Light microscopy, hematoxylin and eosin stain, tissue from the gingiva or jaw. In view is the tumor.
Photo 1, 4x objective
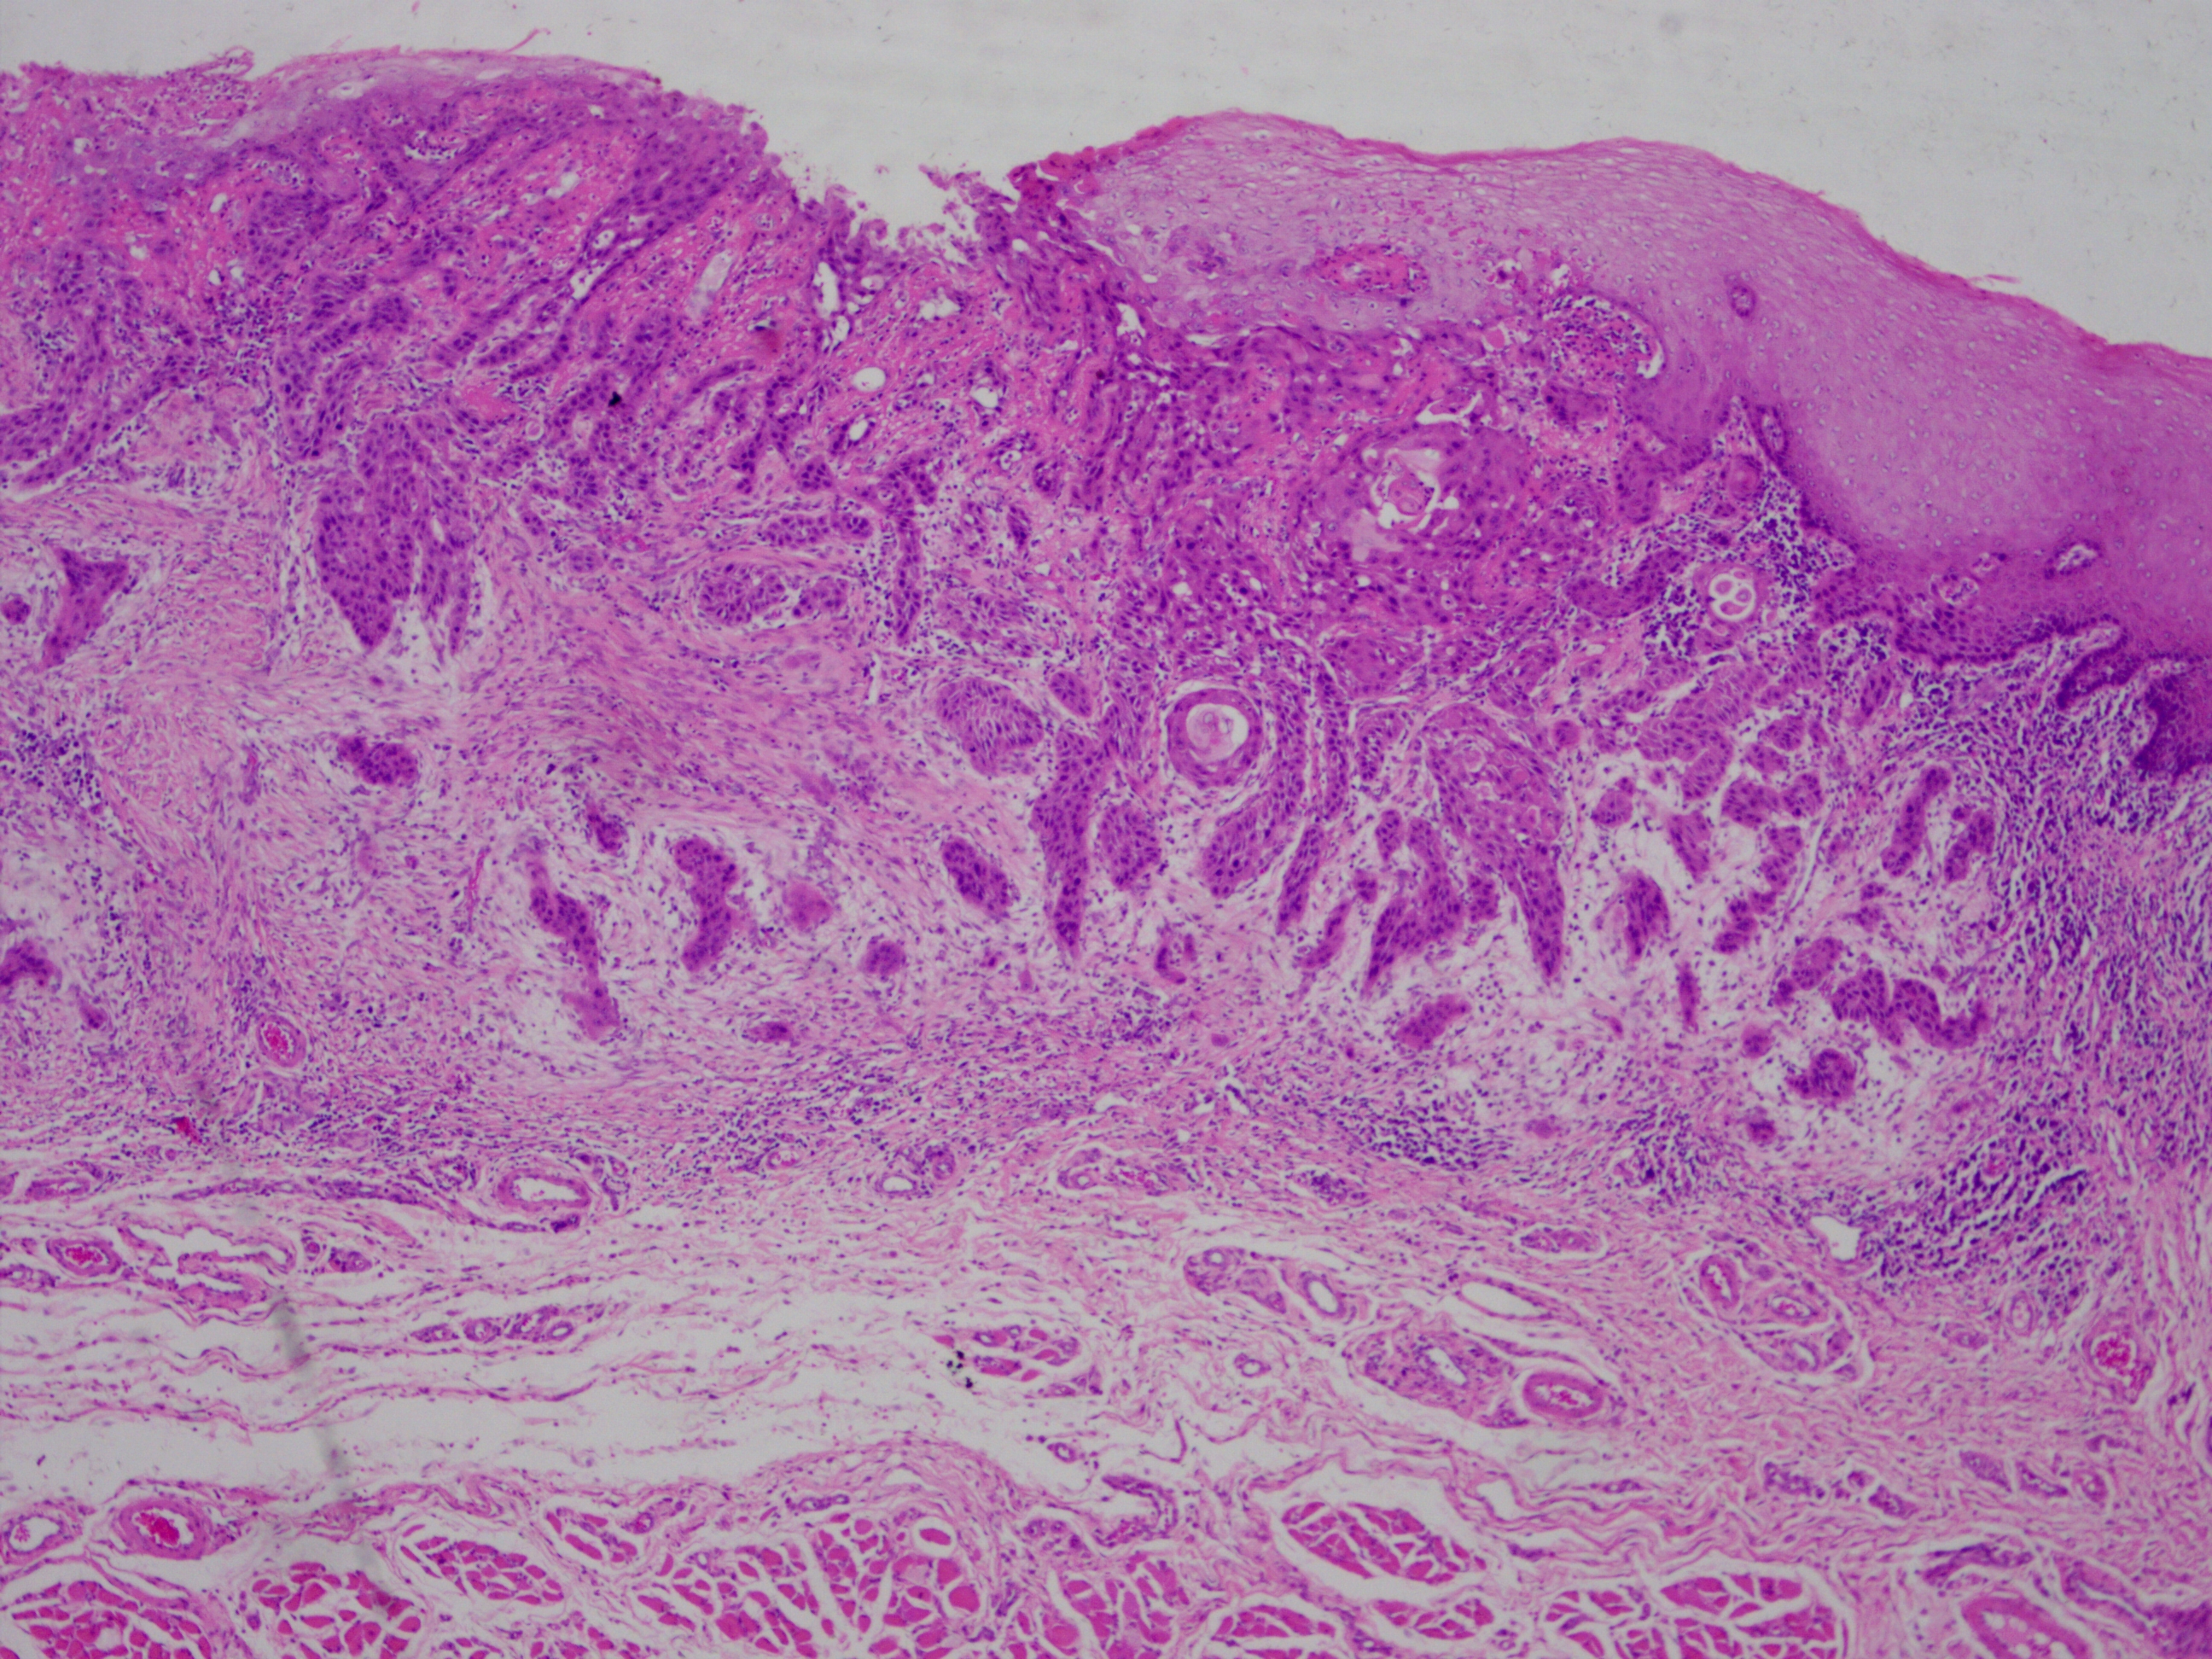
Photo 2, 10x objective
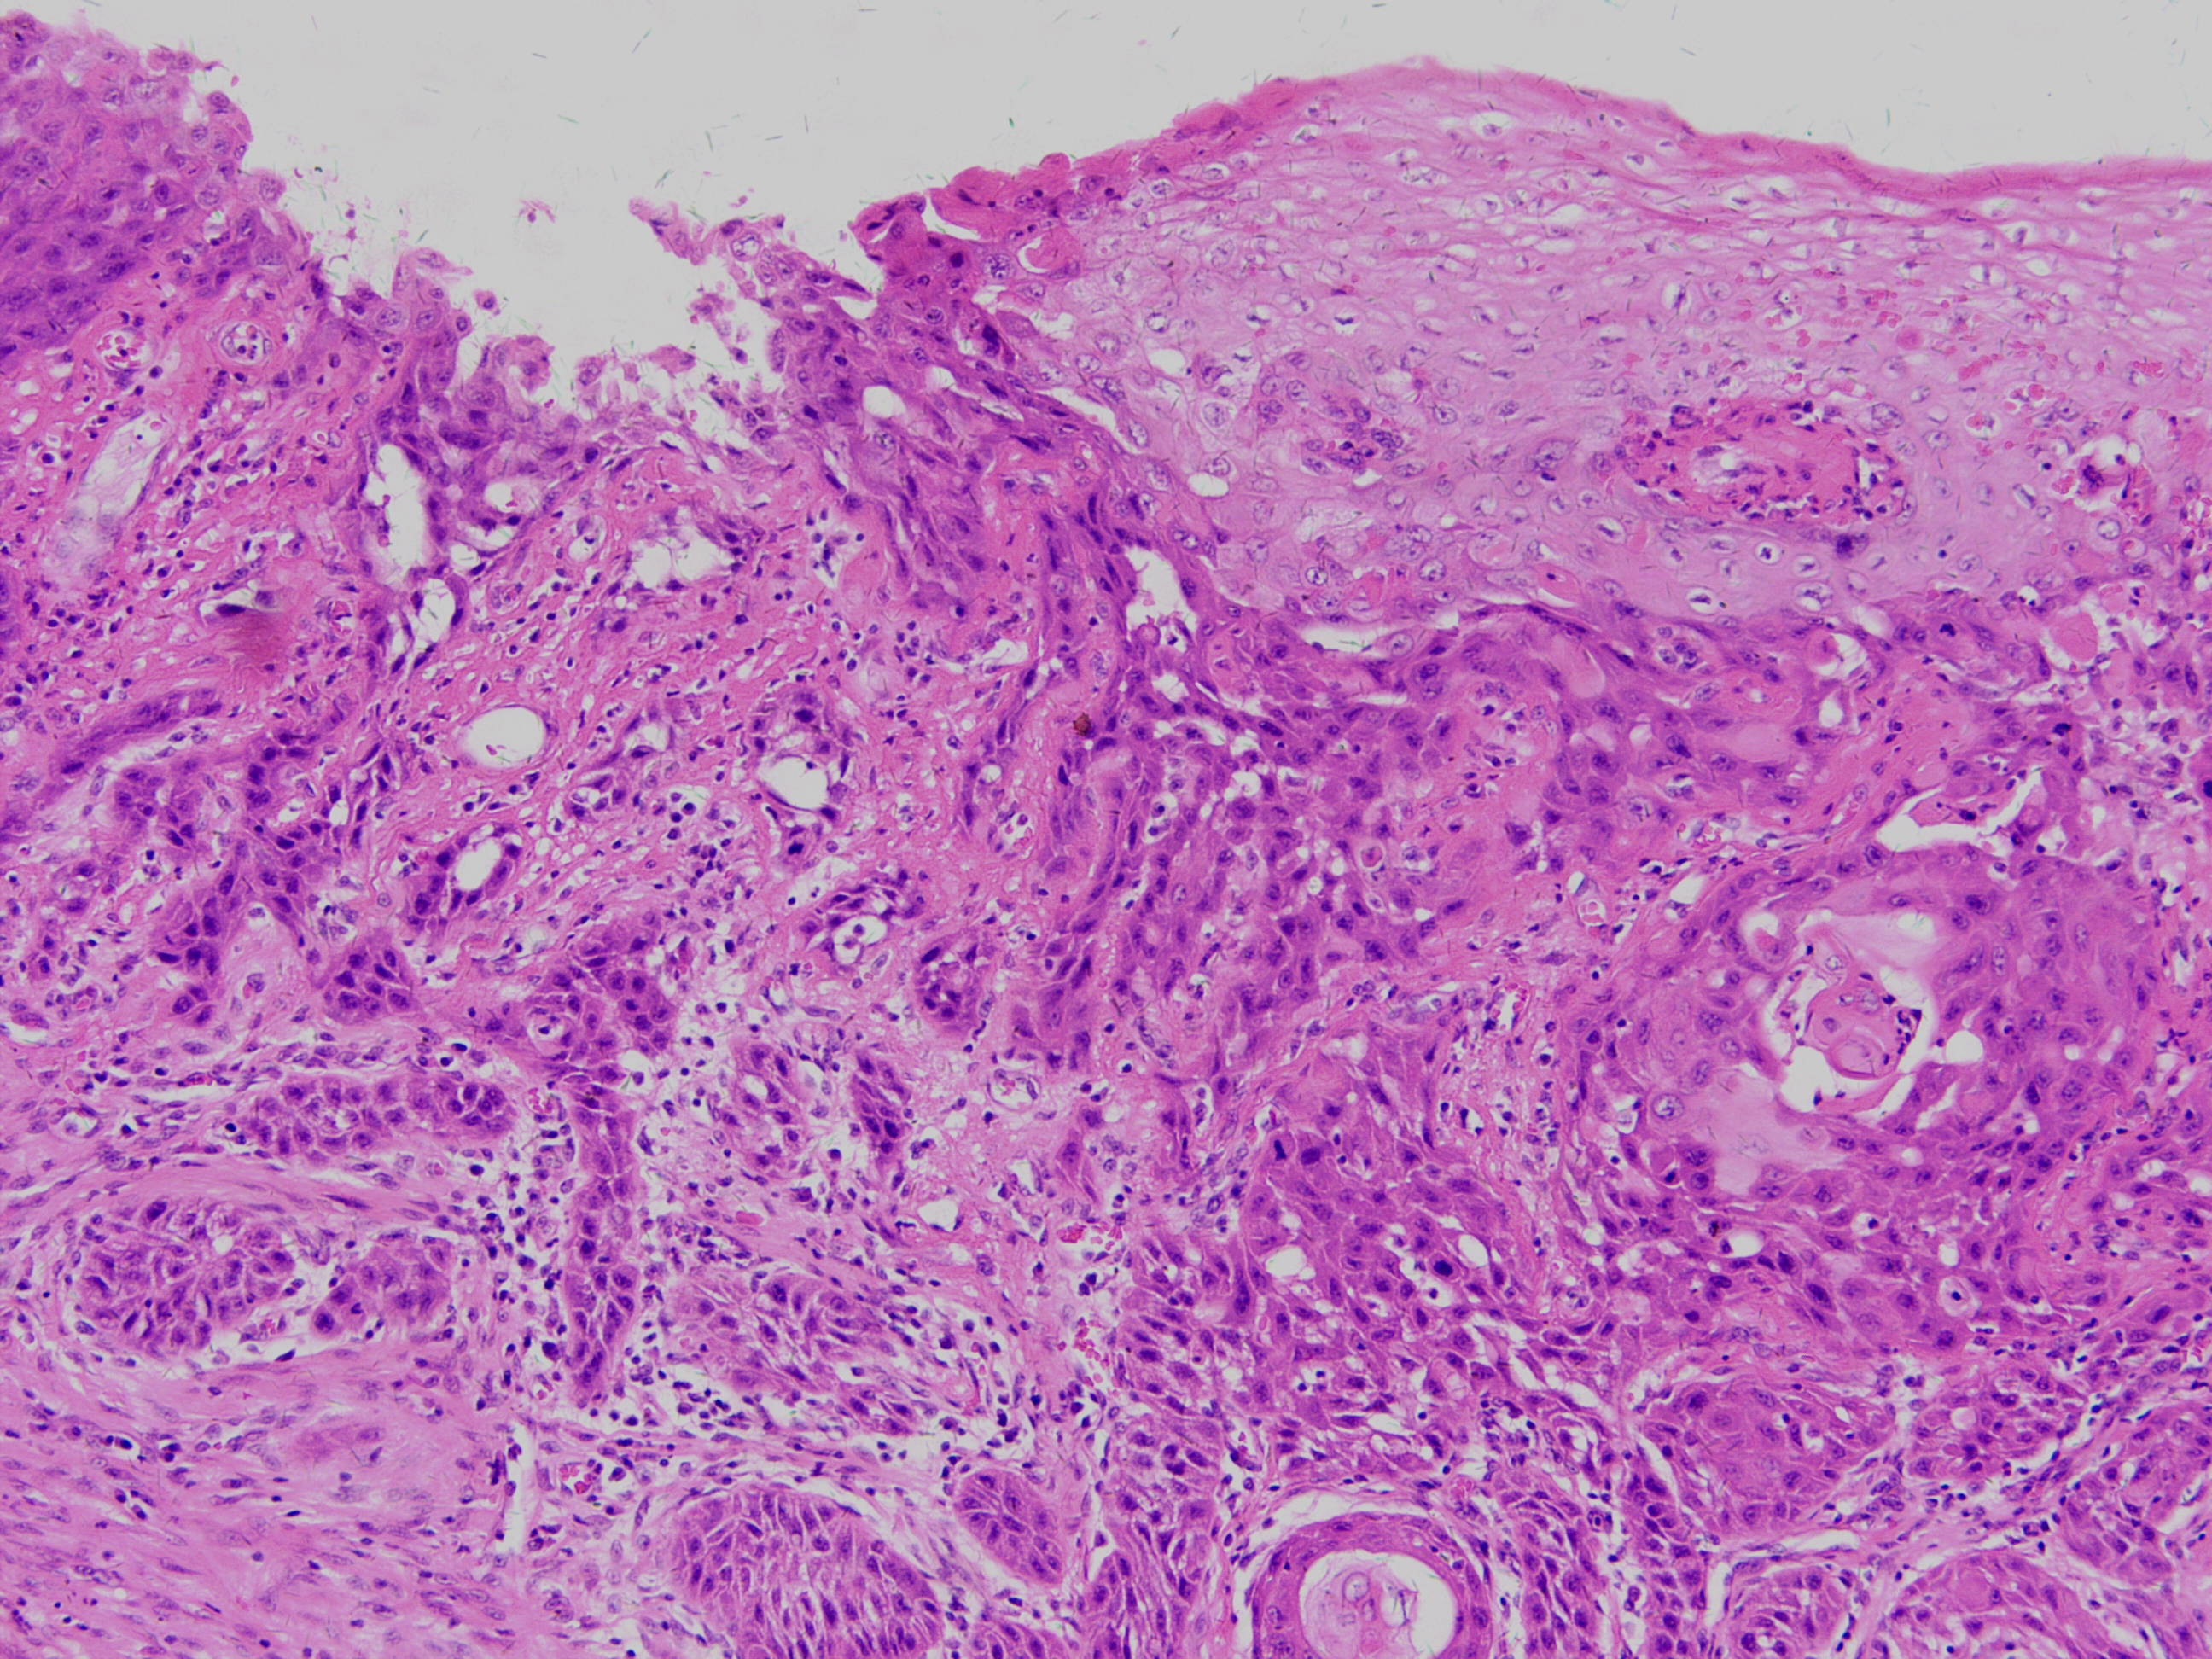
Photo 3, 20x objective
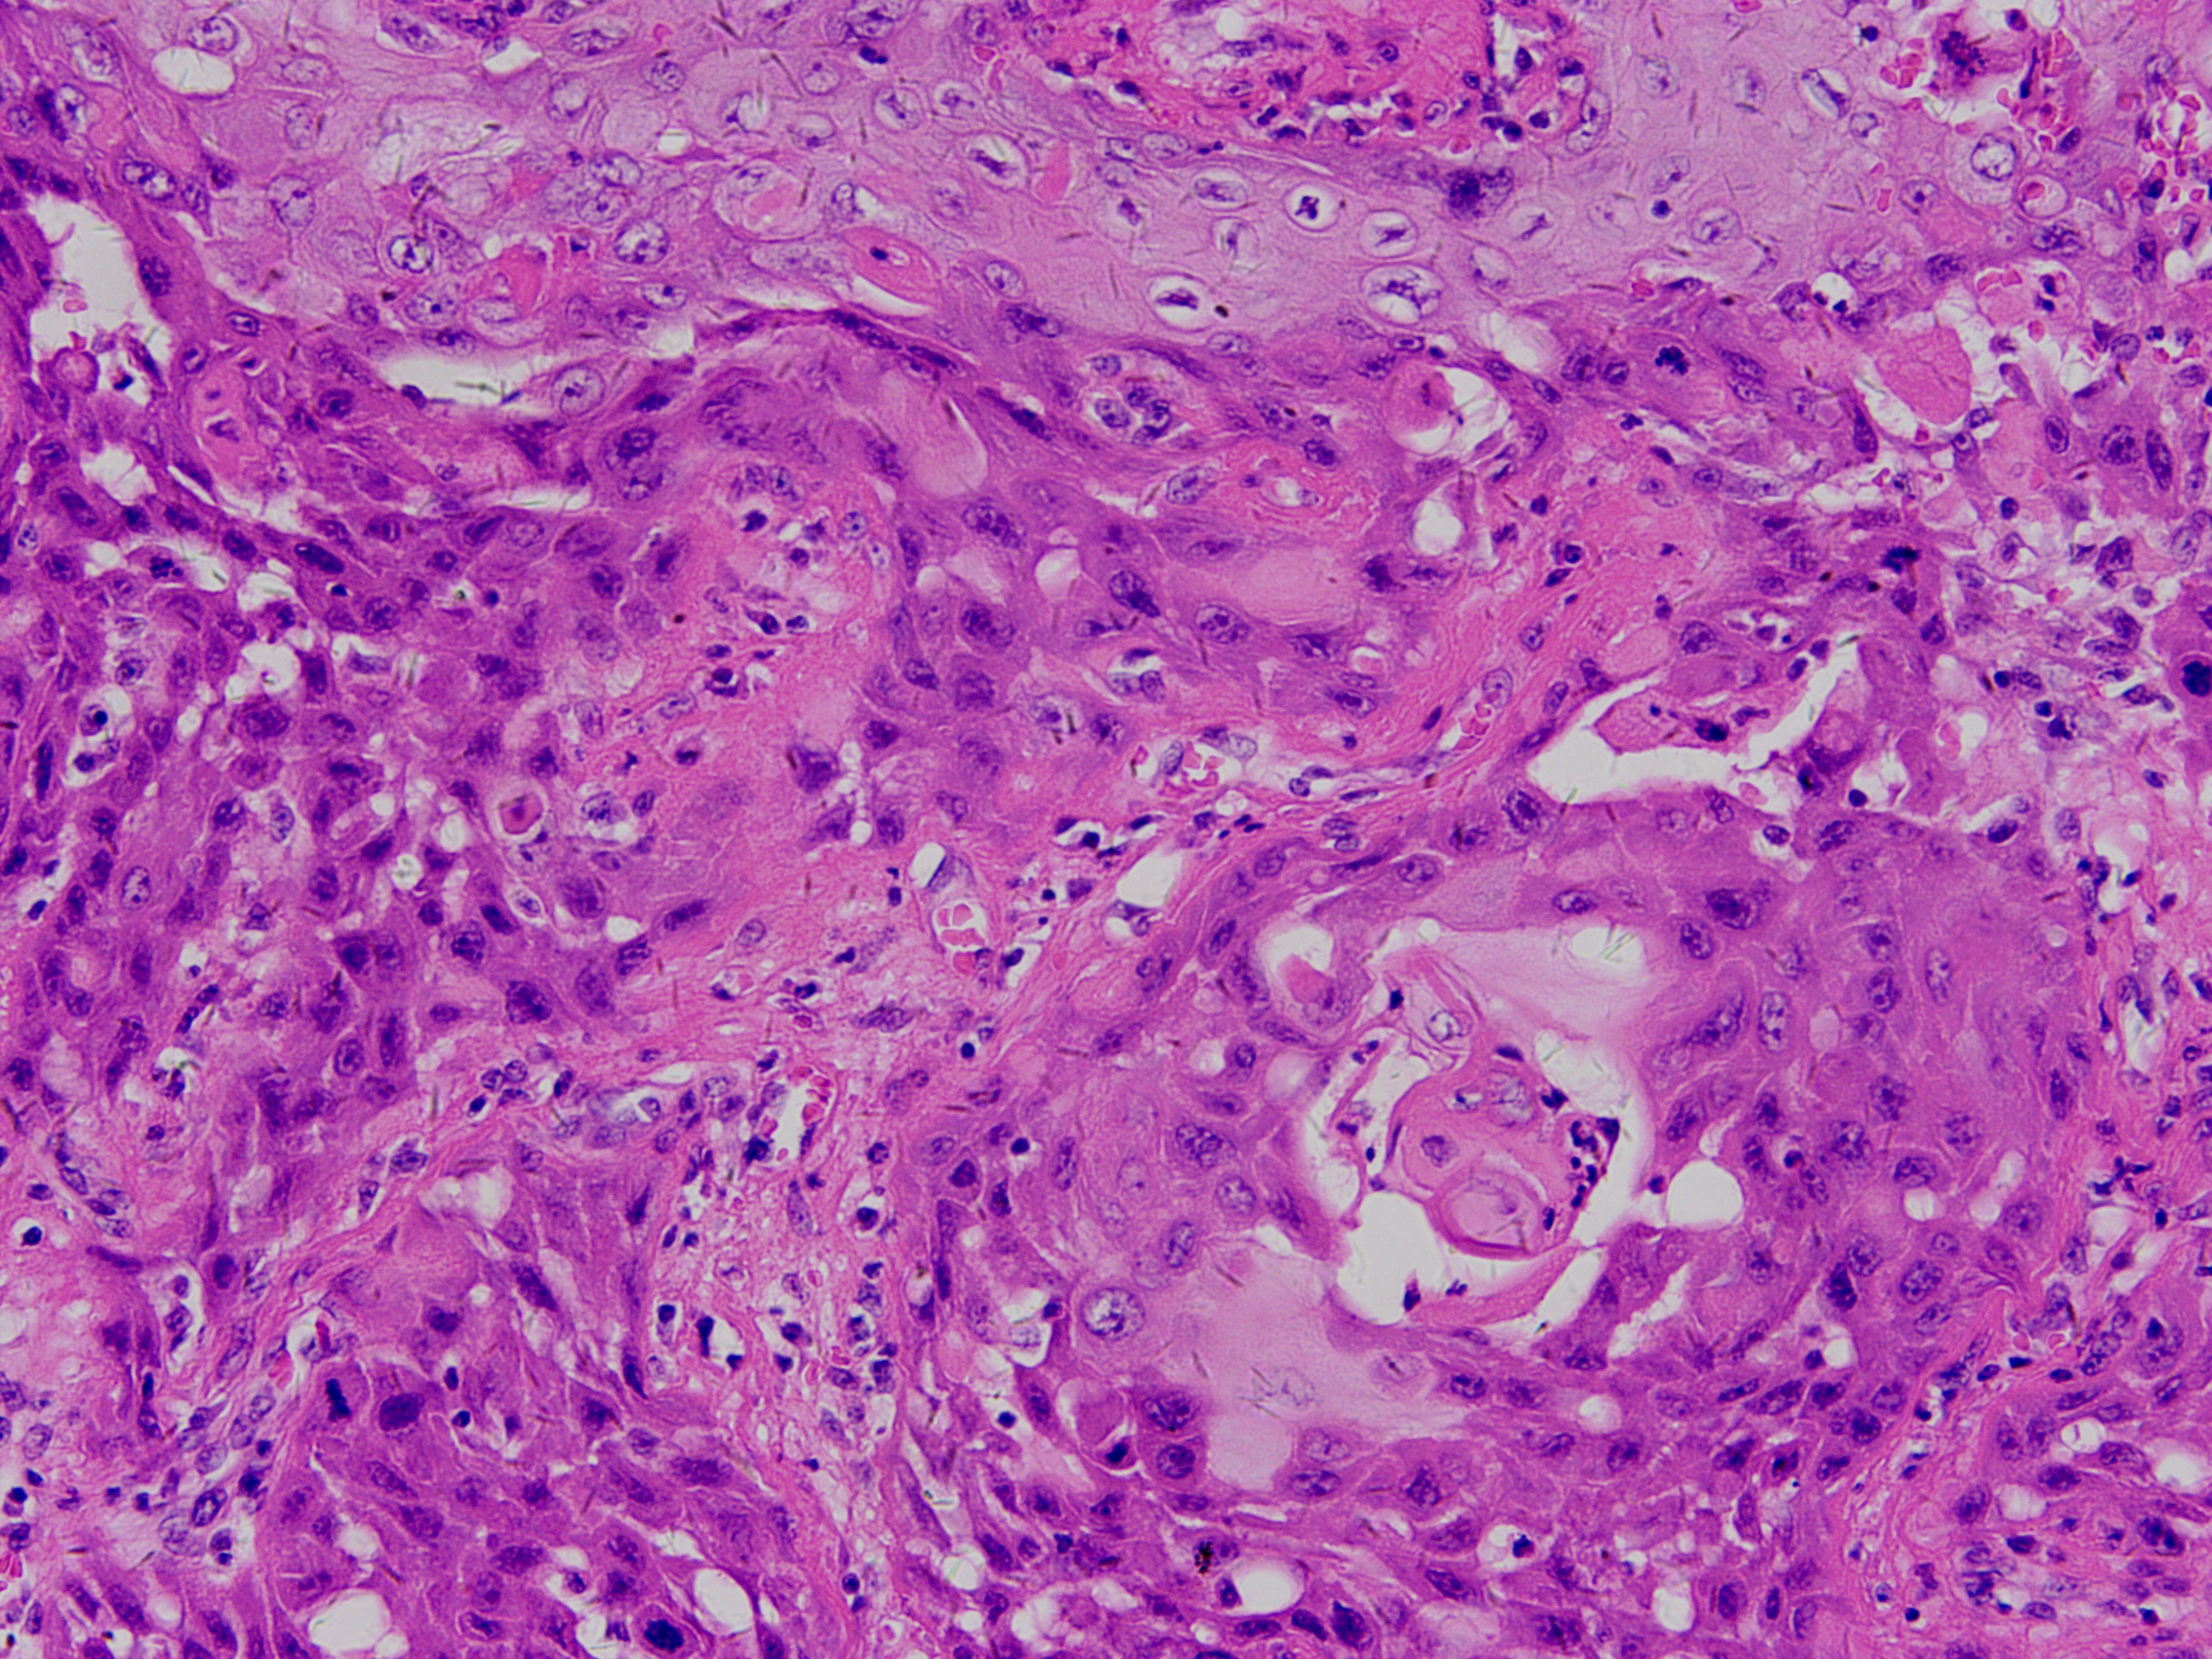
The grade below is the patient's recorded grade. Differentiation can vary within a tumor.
The recorded diagnosis is squamous cell carcinoma (SCC), moderately differentiated.